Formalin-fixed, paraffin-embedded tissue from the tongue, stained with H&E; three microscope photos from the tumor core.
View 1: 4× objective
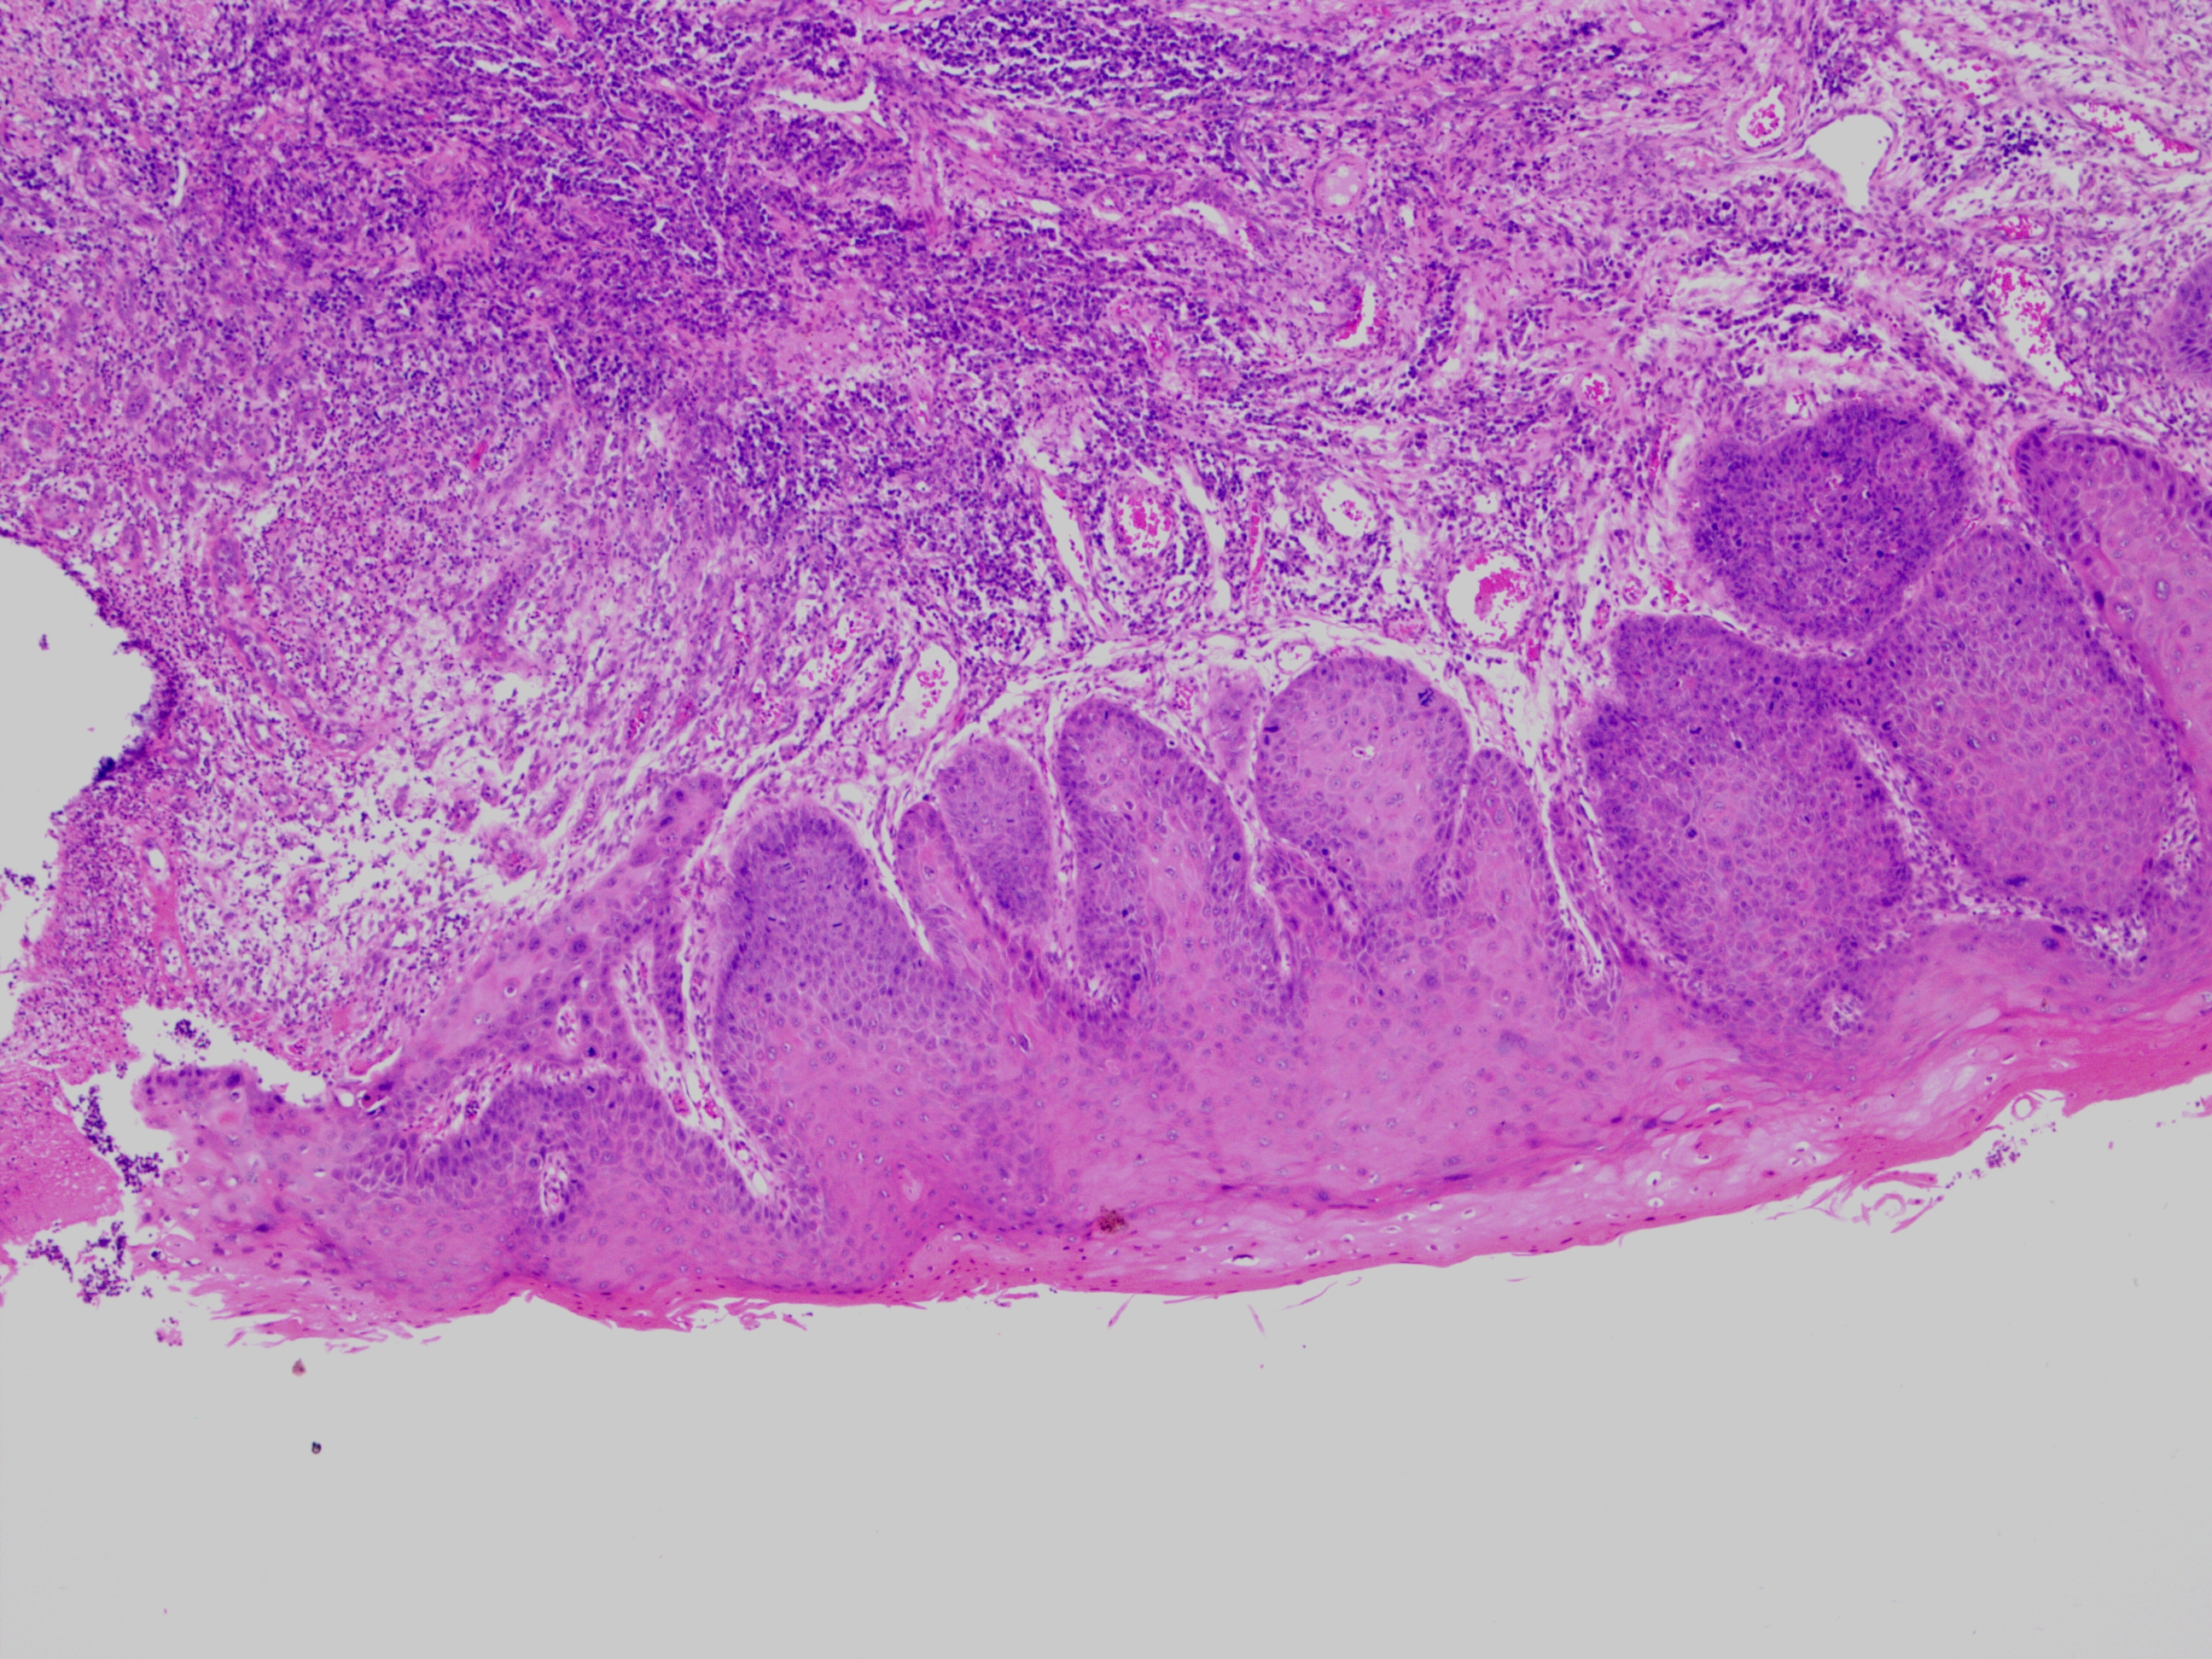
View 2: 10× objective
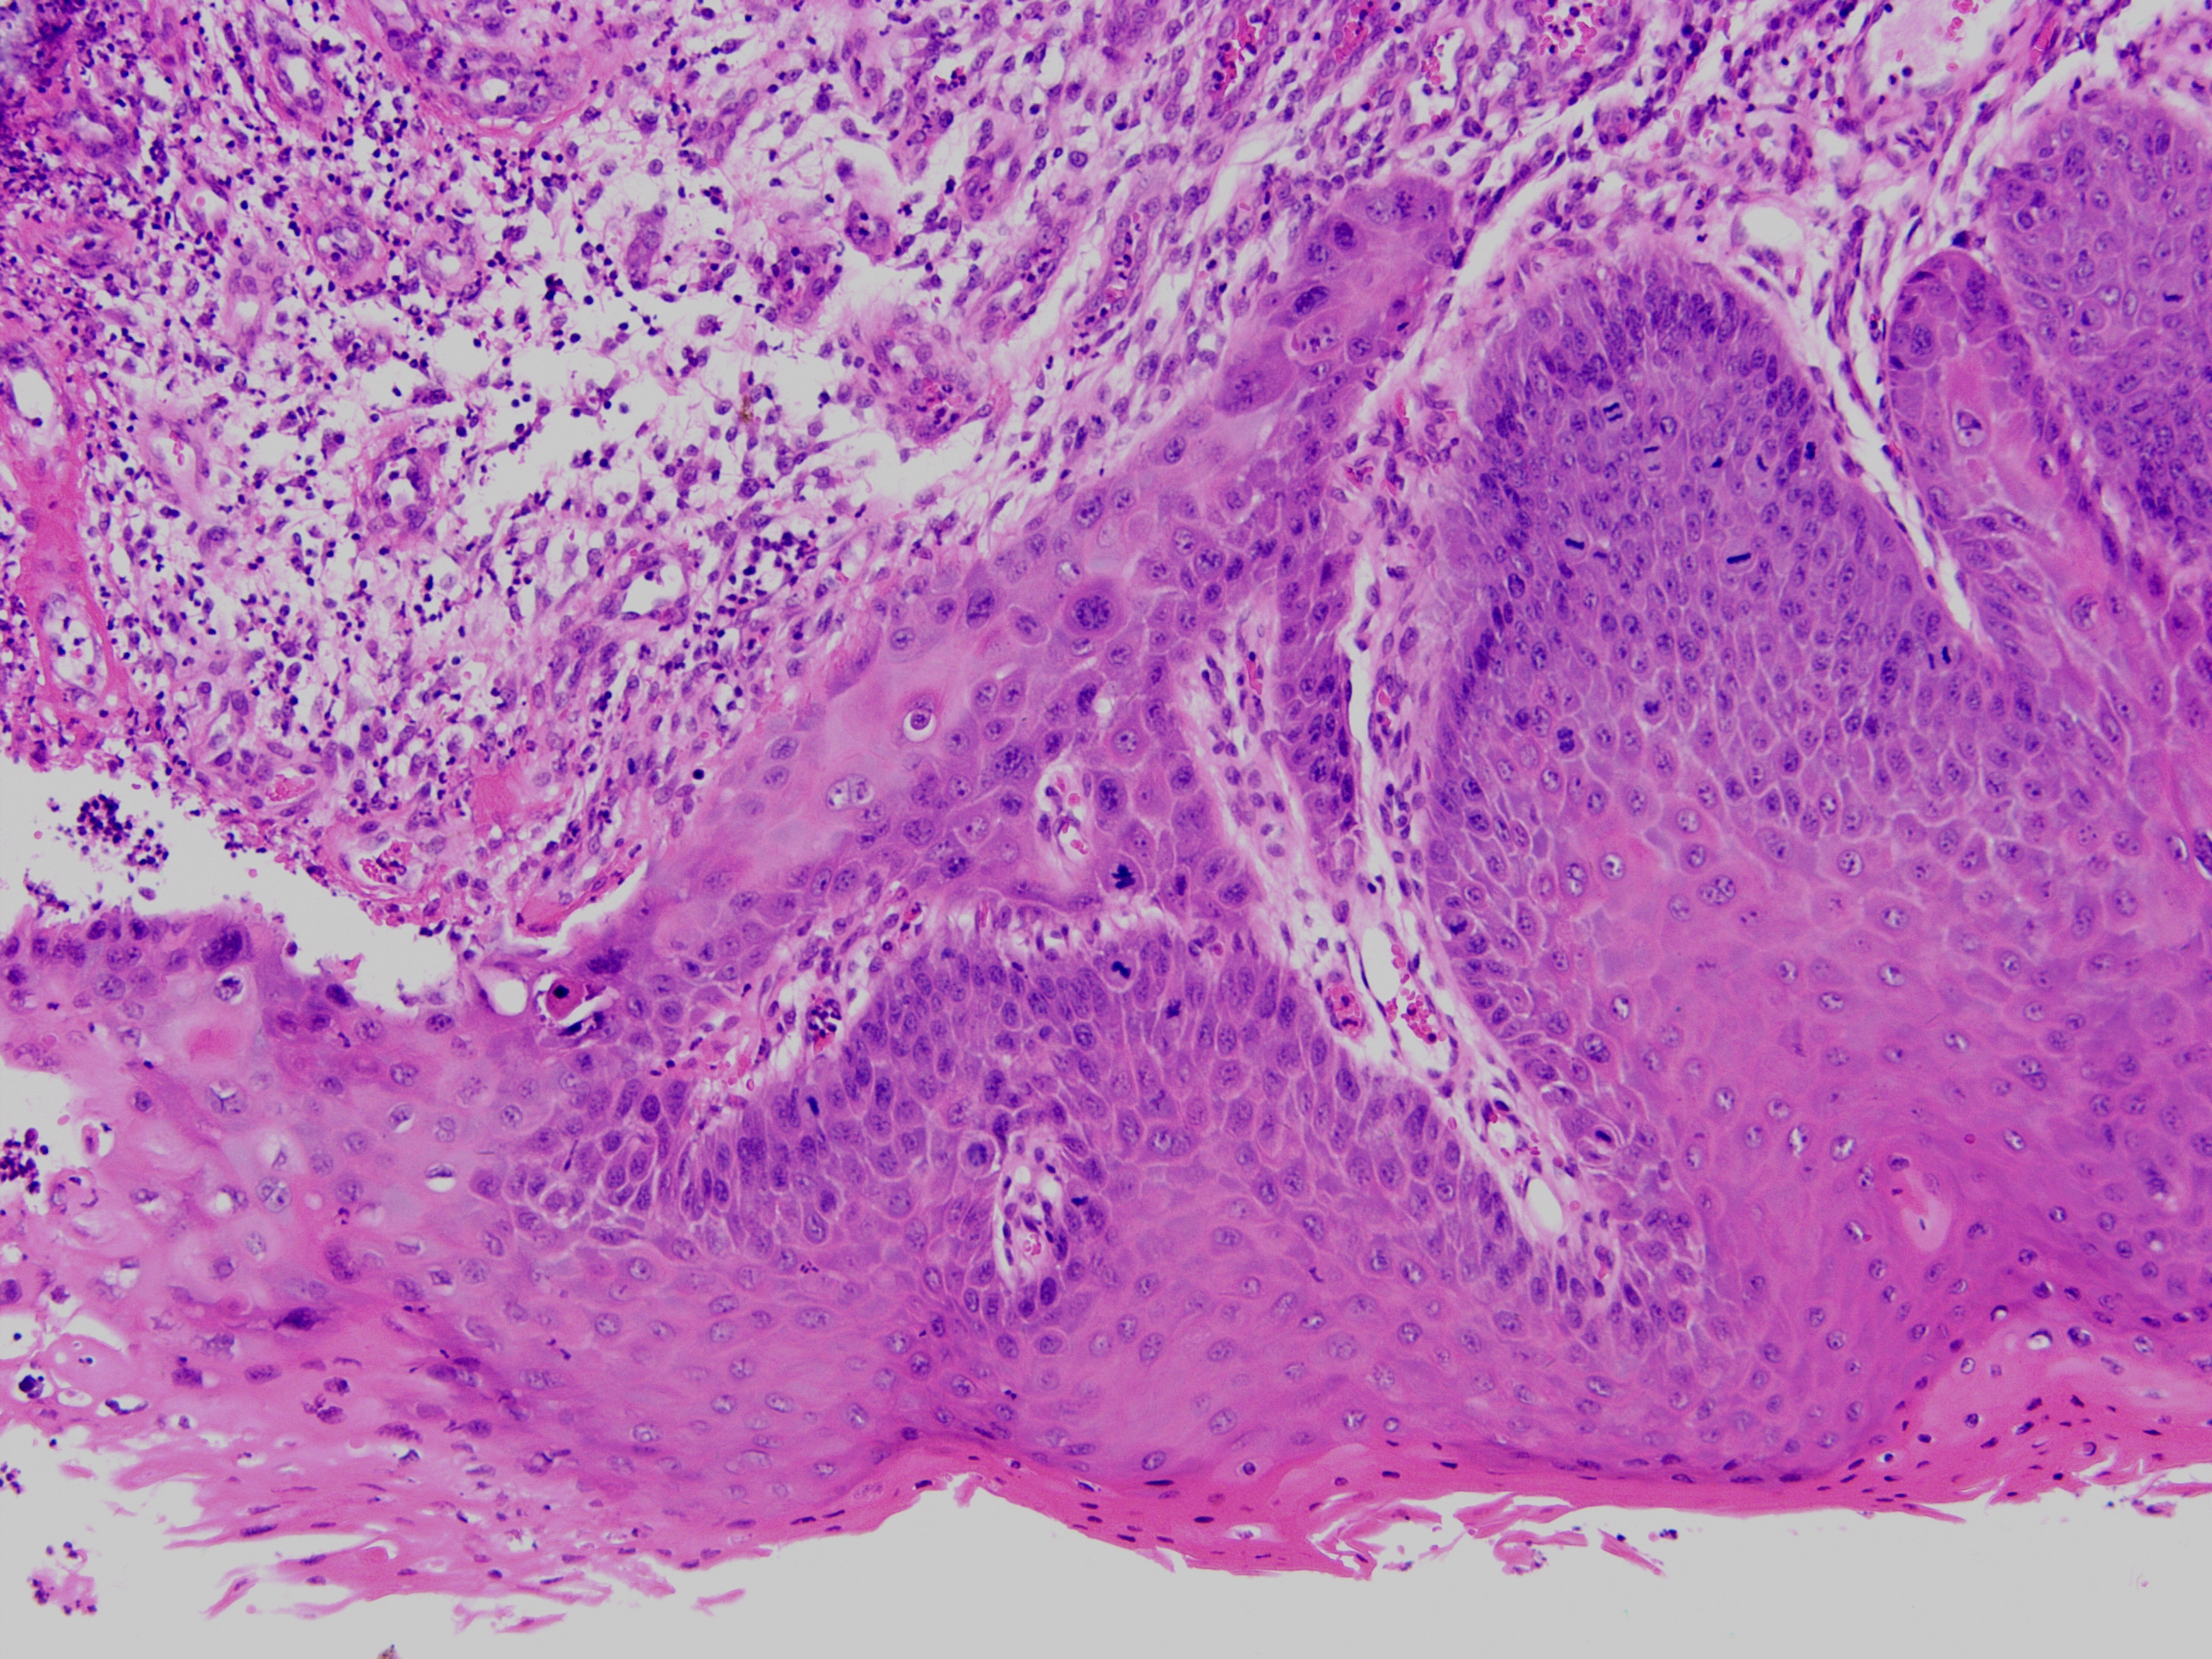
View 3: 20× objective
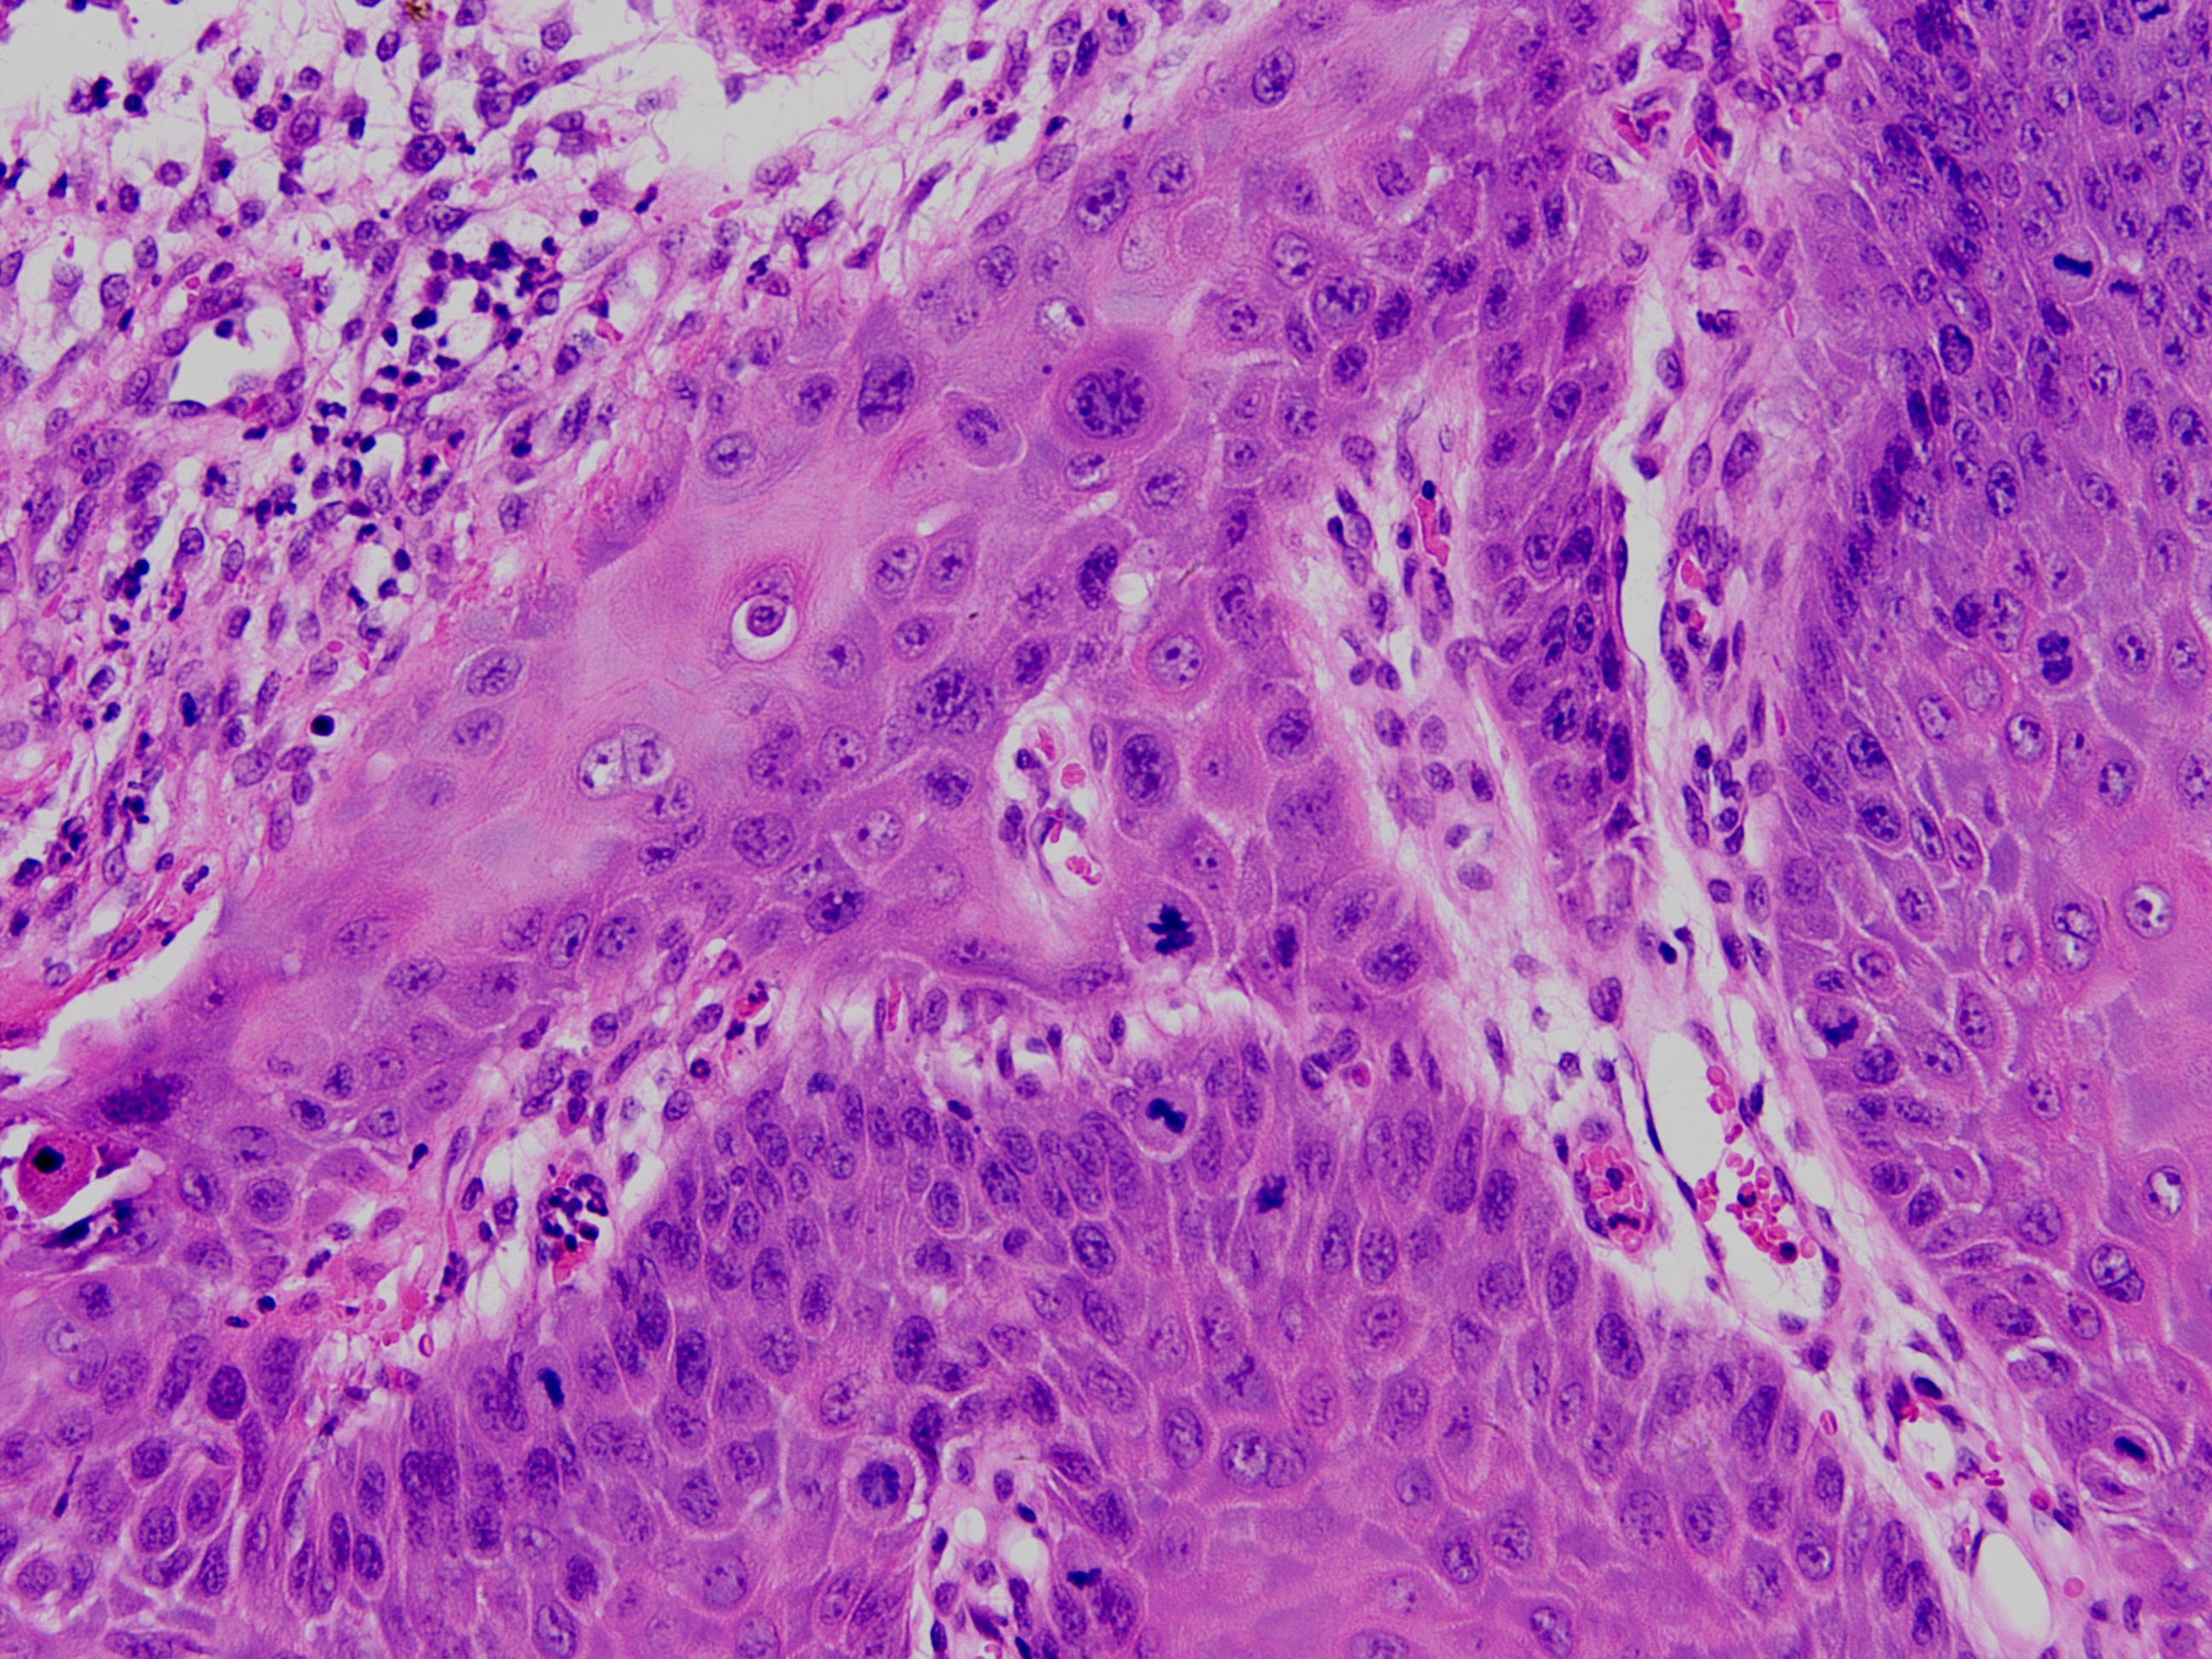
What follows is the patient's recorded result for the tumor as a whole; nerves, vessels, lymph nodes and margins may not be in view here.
The recorded diagnosis is squamous cell carcinoma (SCC), well differentiated. No evidence of perineural invasion, vascular invasion or lymph node metastasis is recorded. The resection margin was clear of tumor.